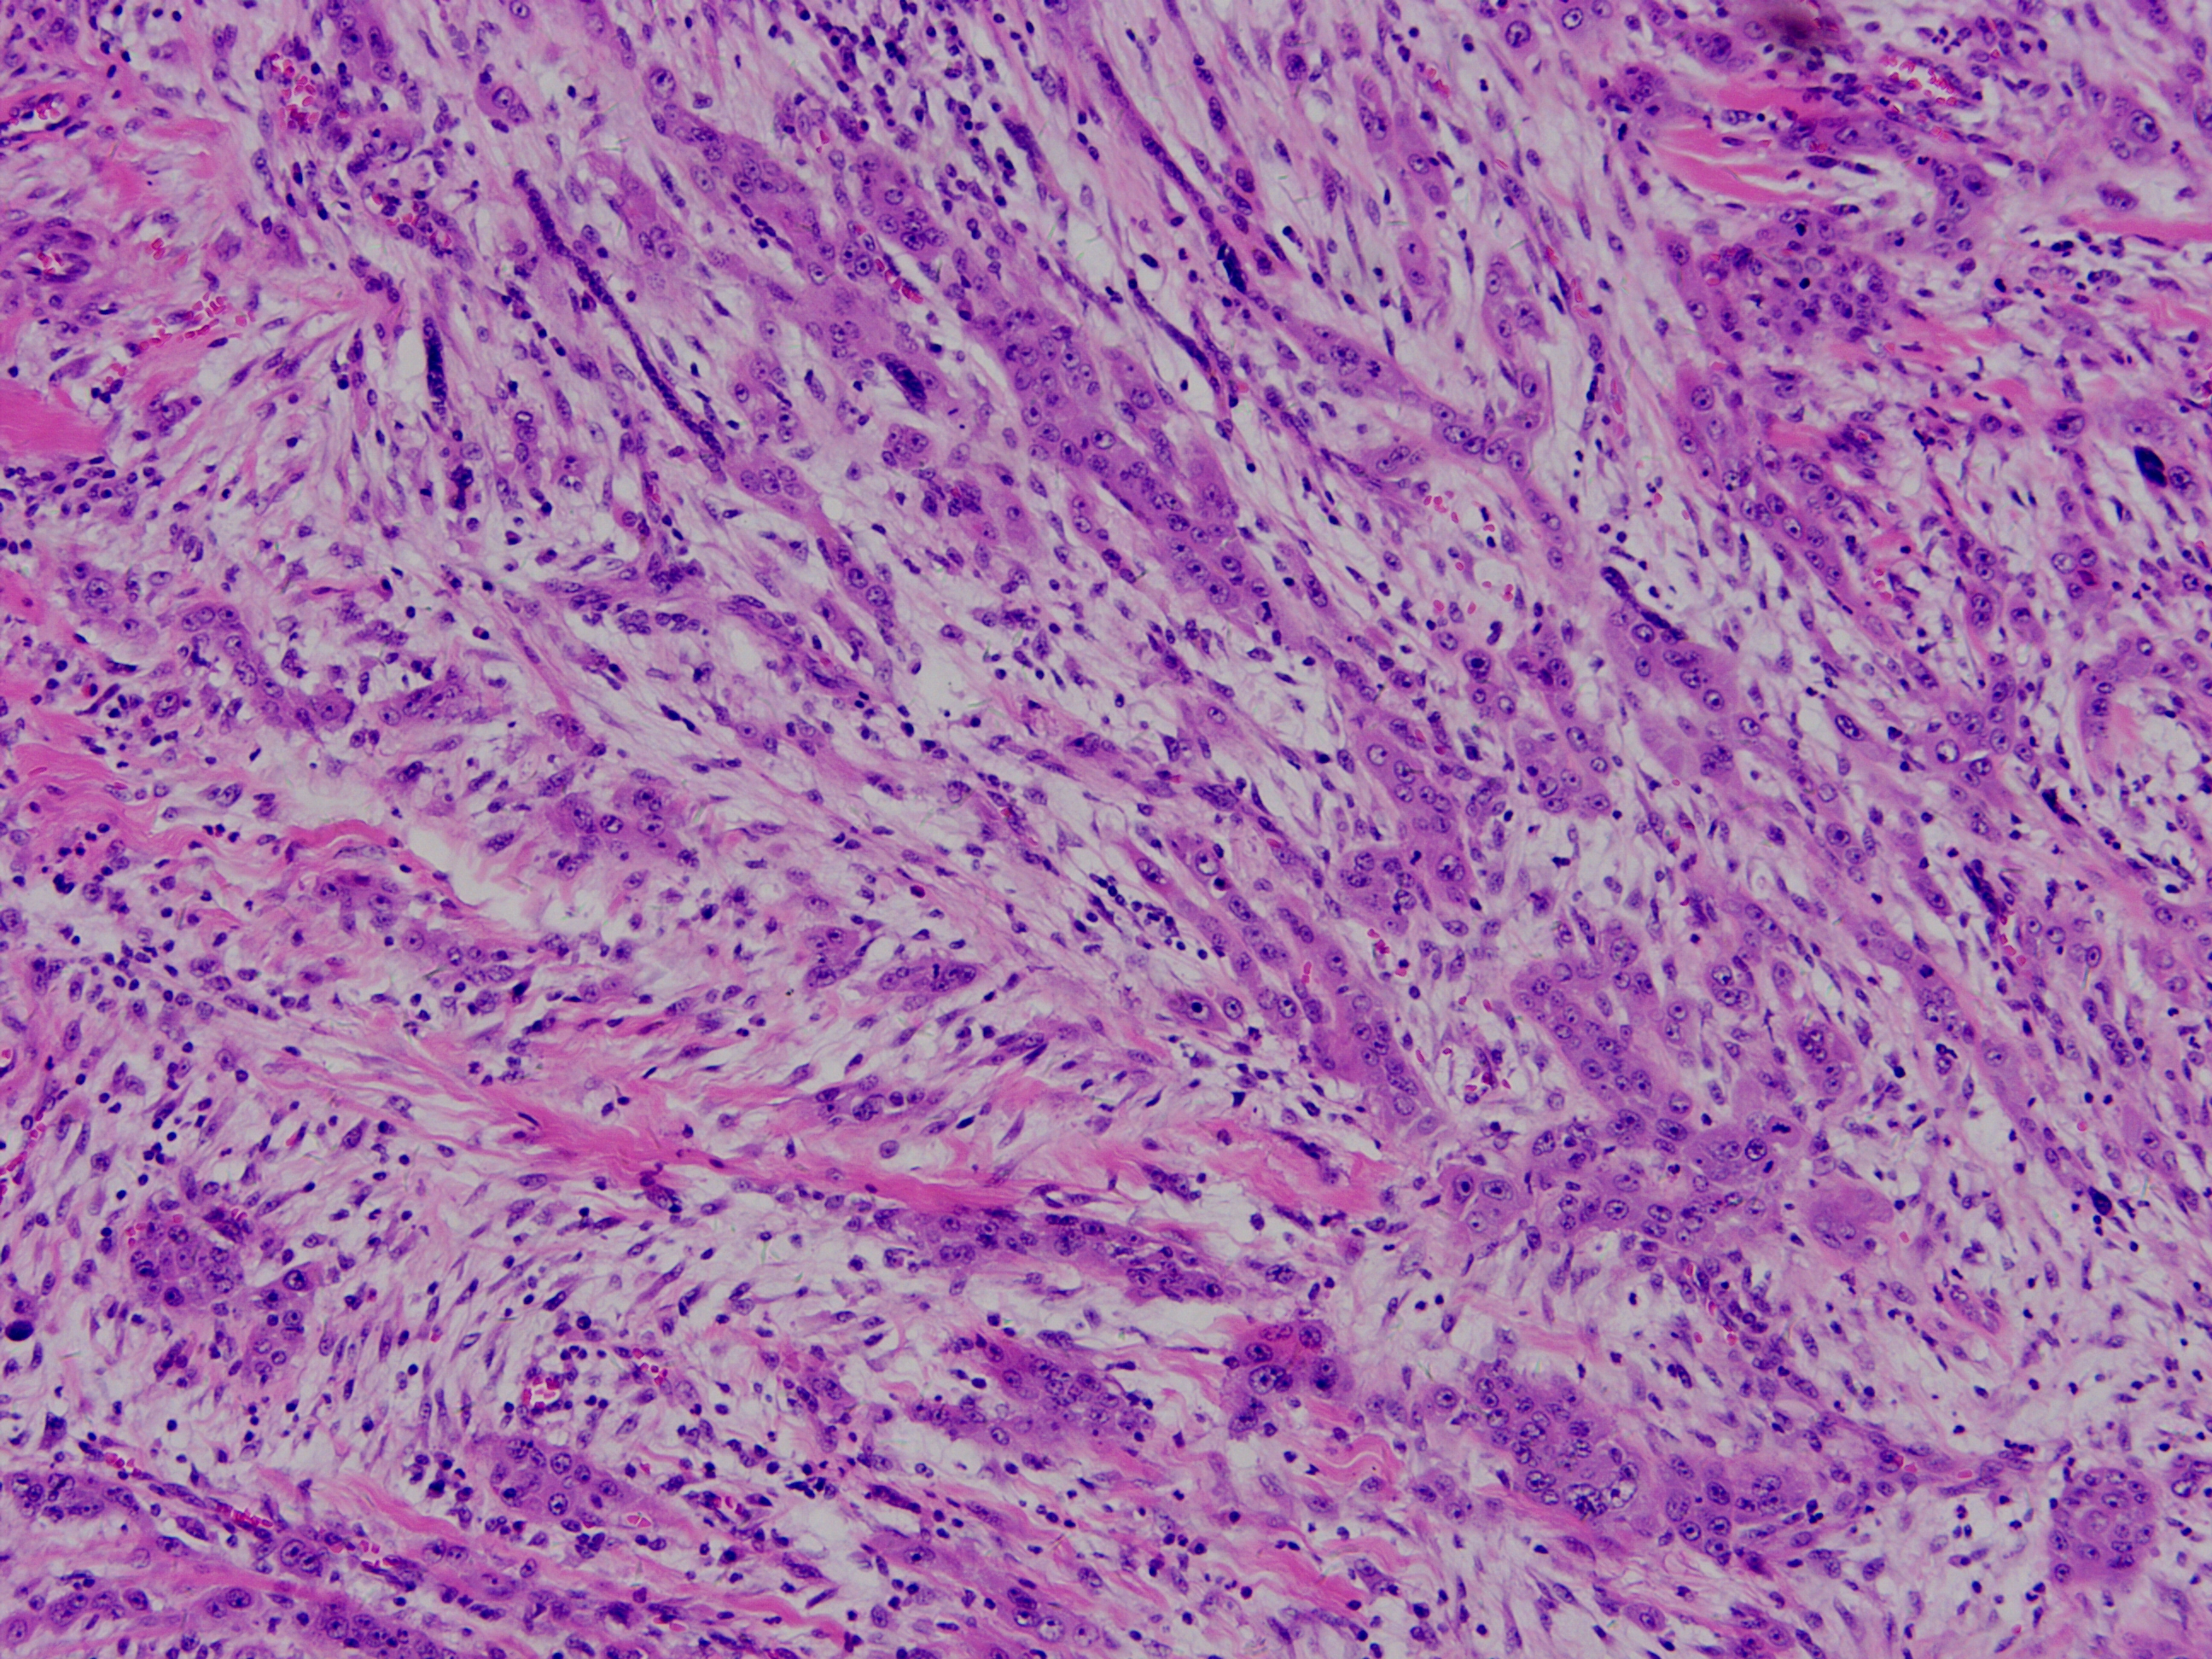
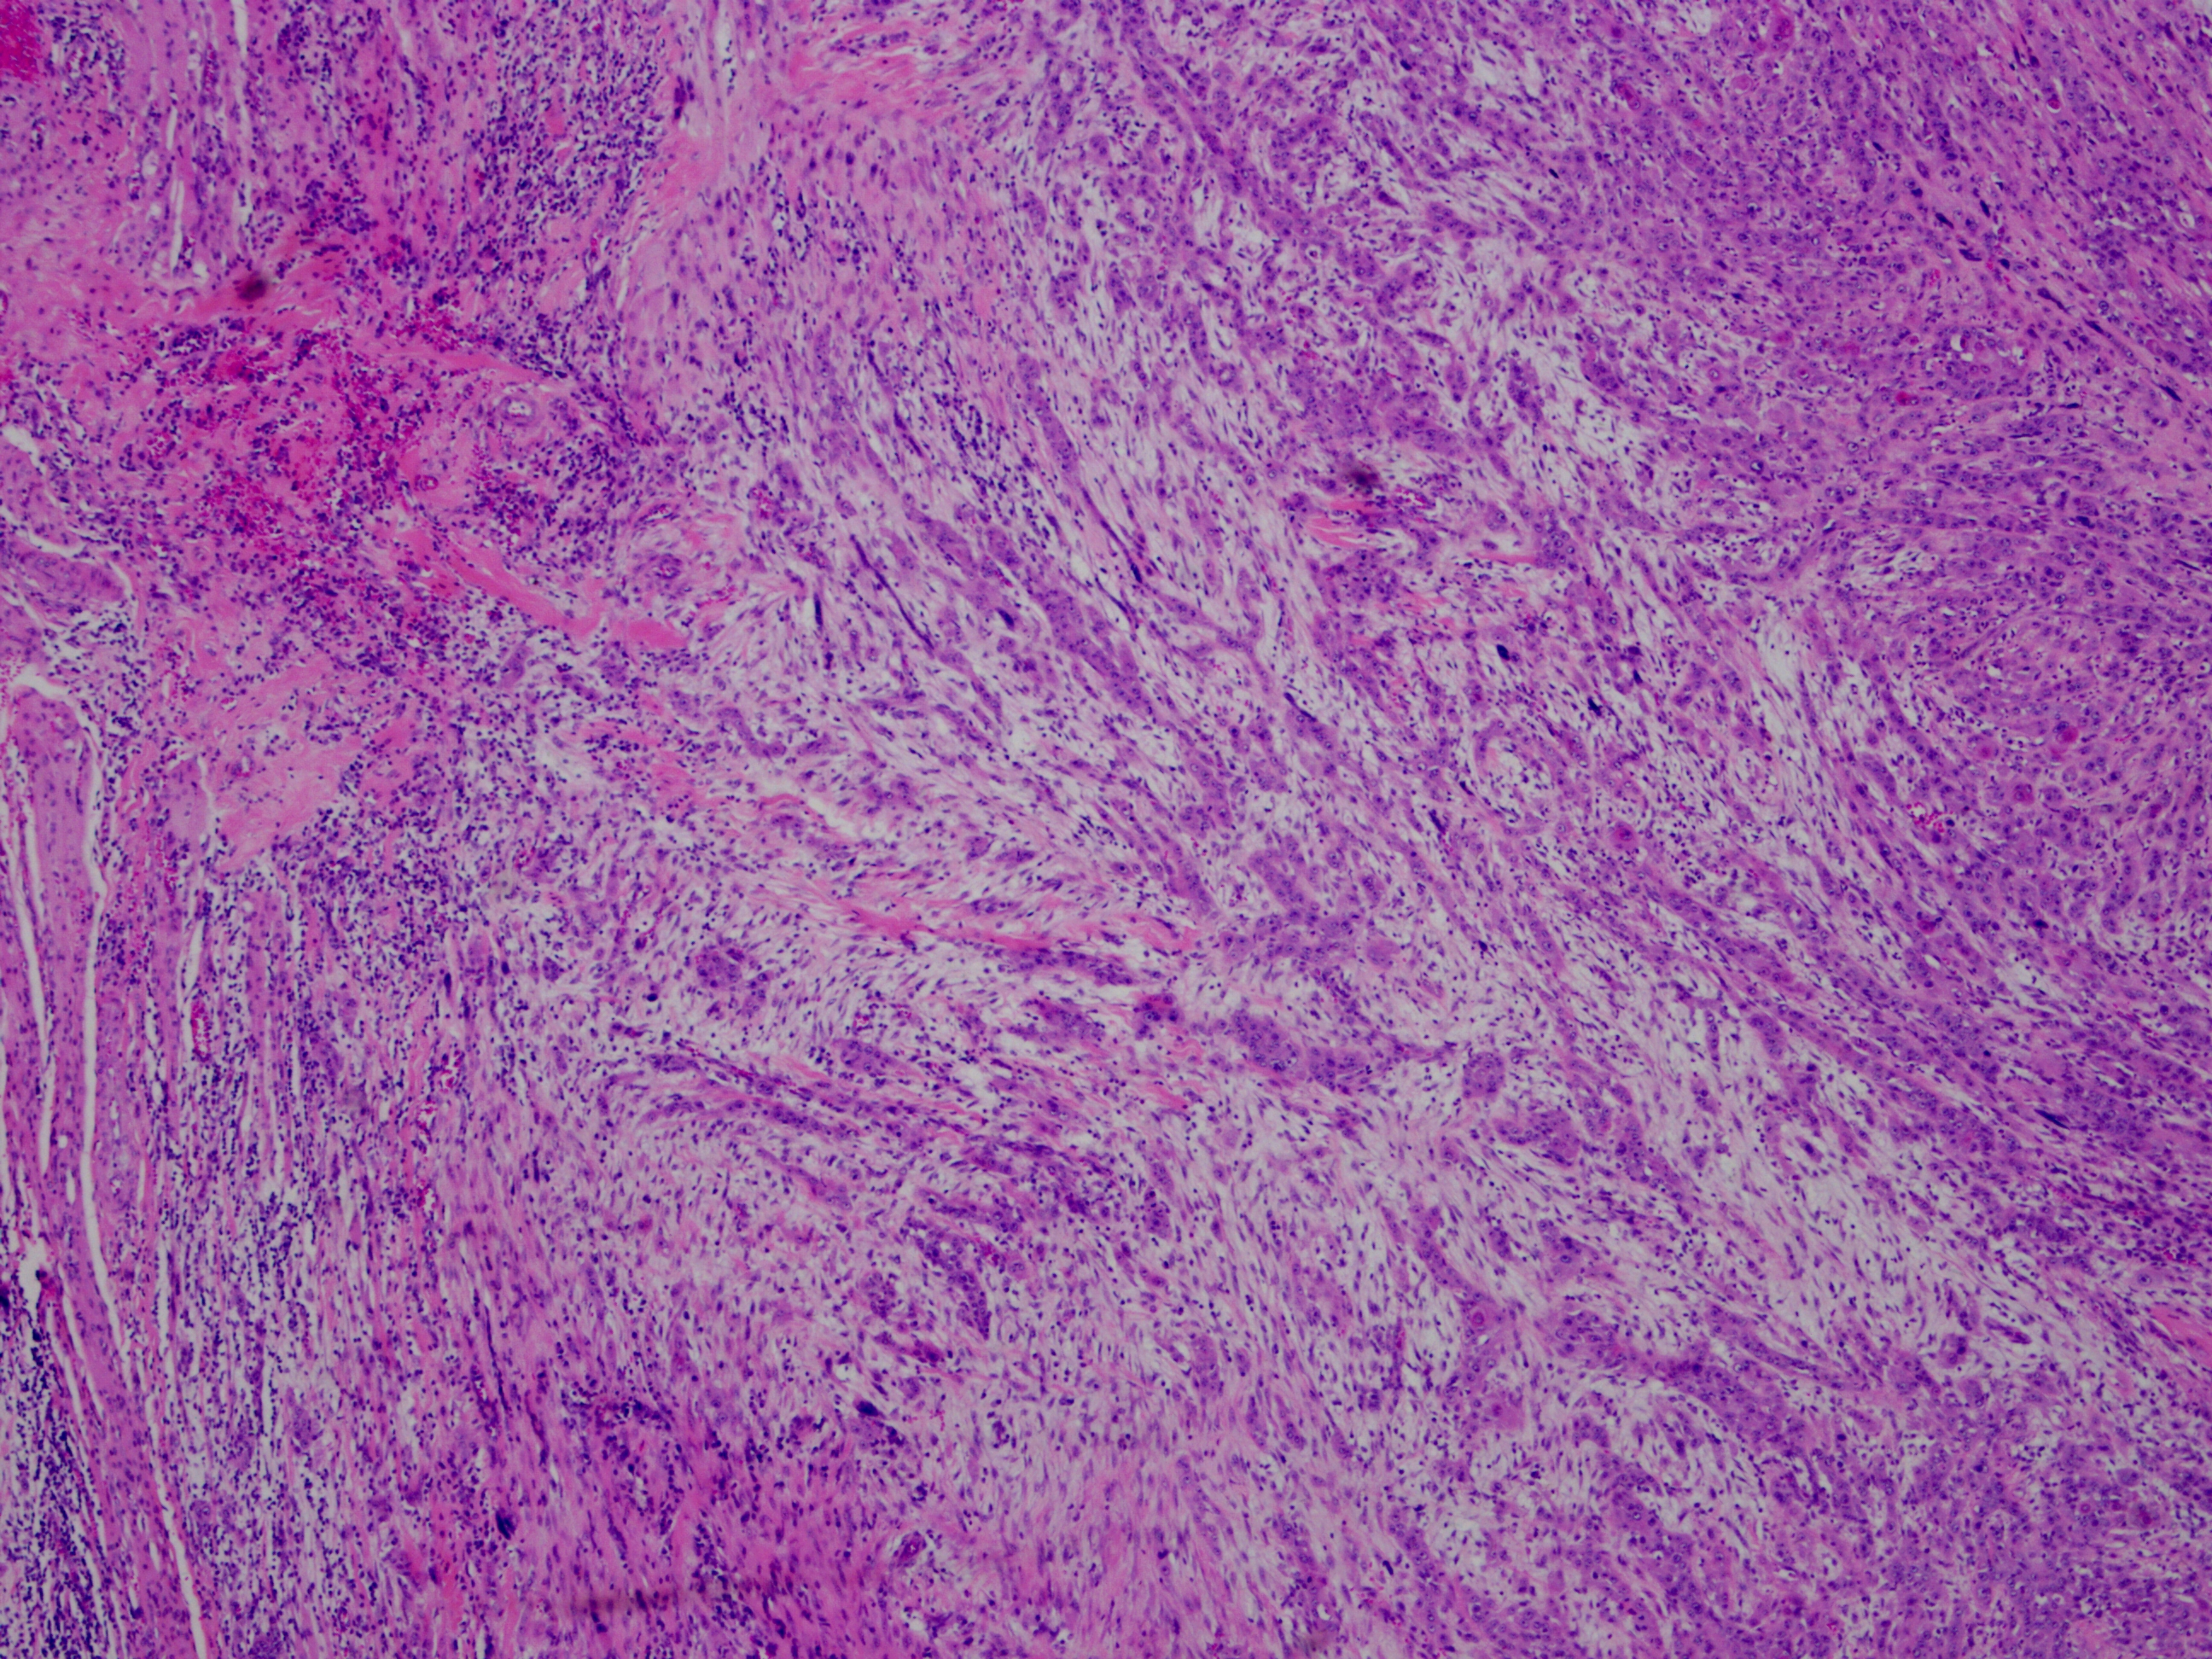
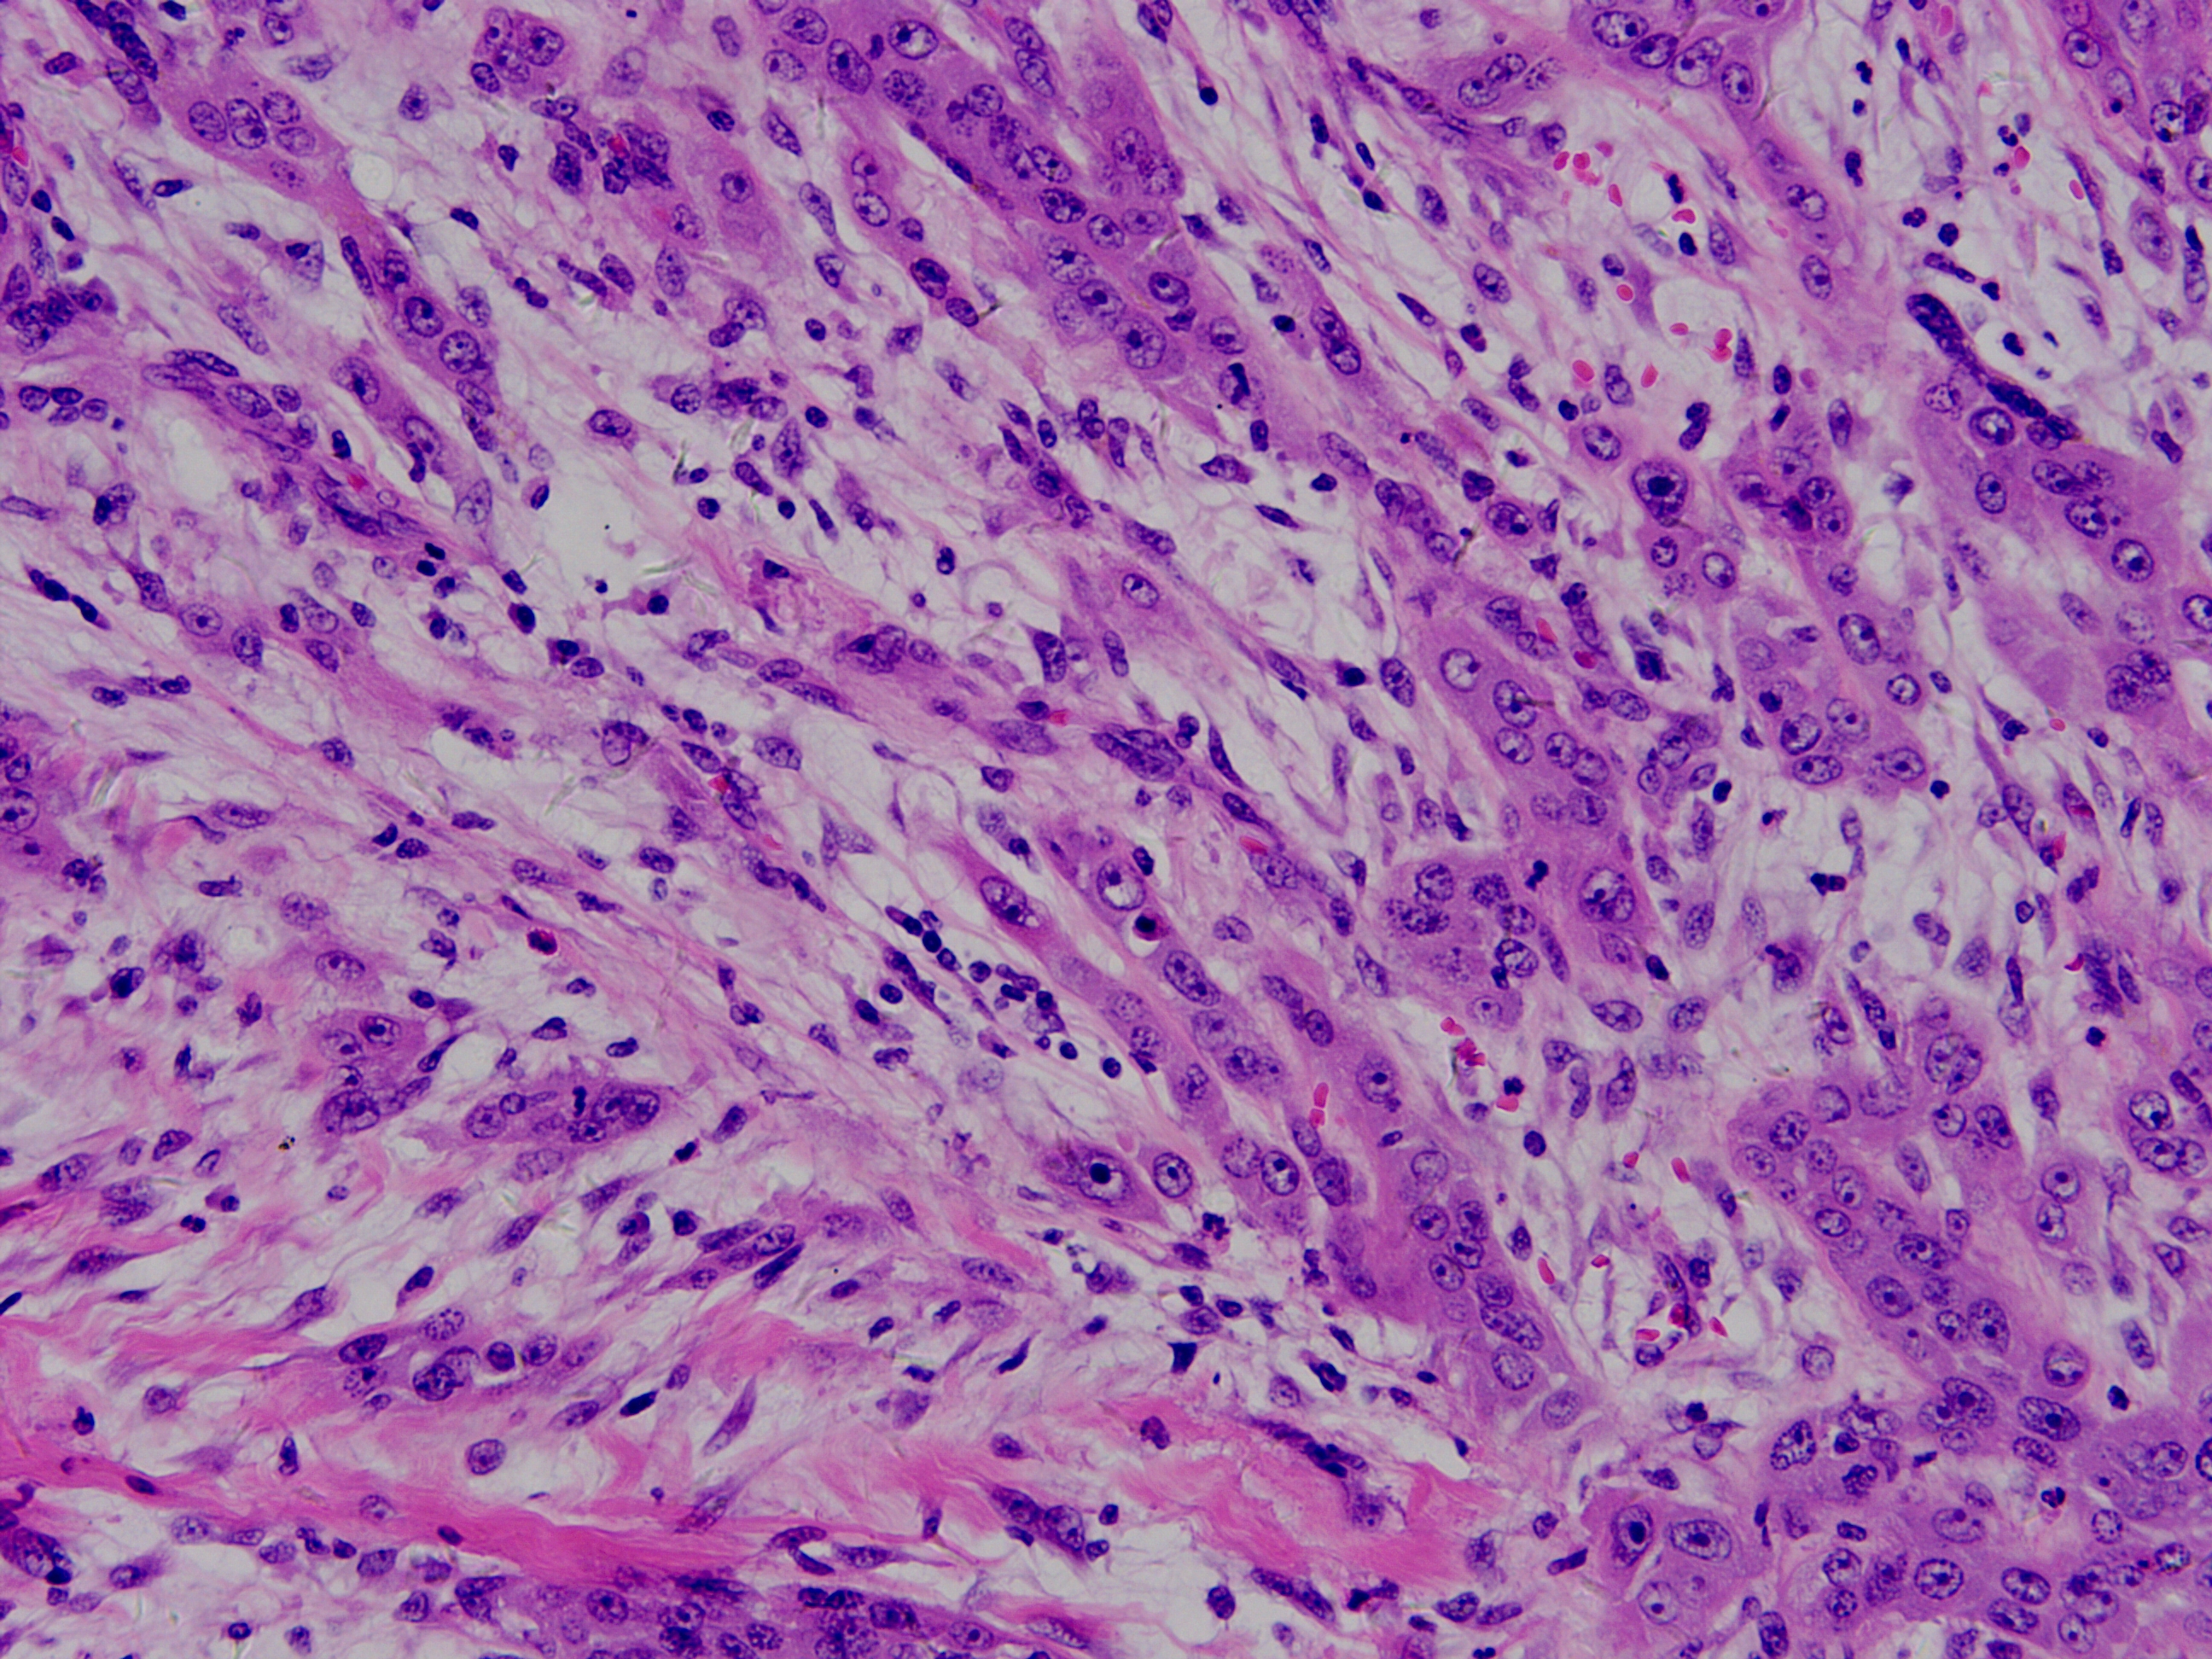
Hematoxylin and eosin section from the gingiva or jaw, with the core of the tumor photographed through the microscope using 10x, 4x and 20x objectives, in that order.
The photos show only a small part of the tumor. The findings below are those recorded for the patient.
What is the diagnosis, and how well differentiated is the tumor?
Squamous cell carcinoma, moderately differentiated.
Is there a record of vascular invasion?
No, none was recorded.
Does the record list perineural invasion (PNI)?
No.
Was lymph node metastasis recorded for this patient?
Yes.
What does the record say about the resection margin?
Clear of tumor.